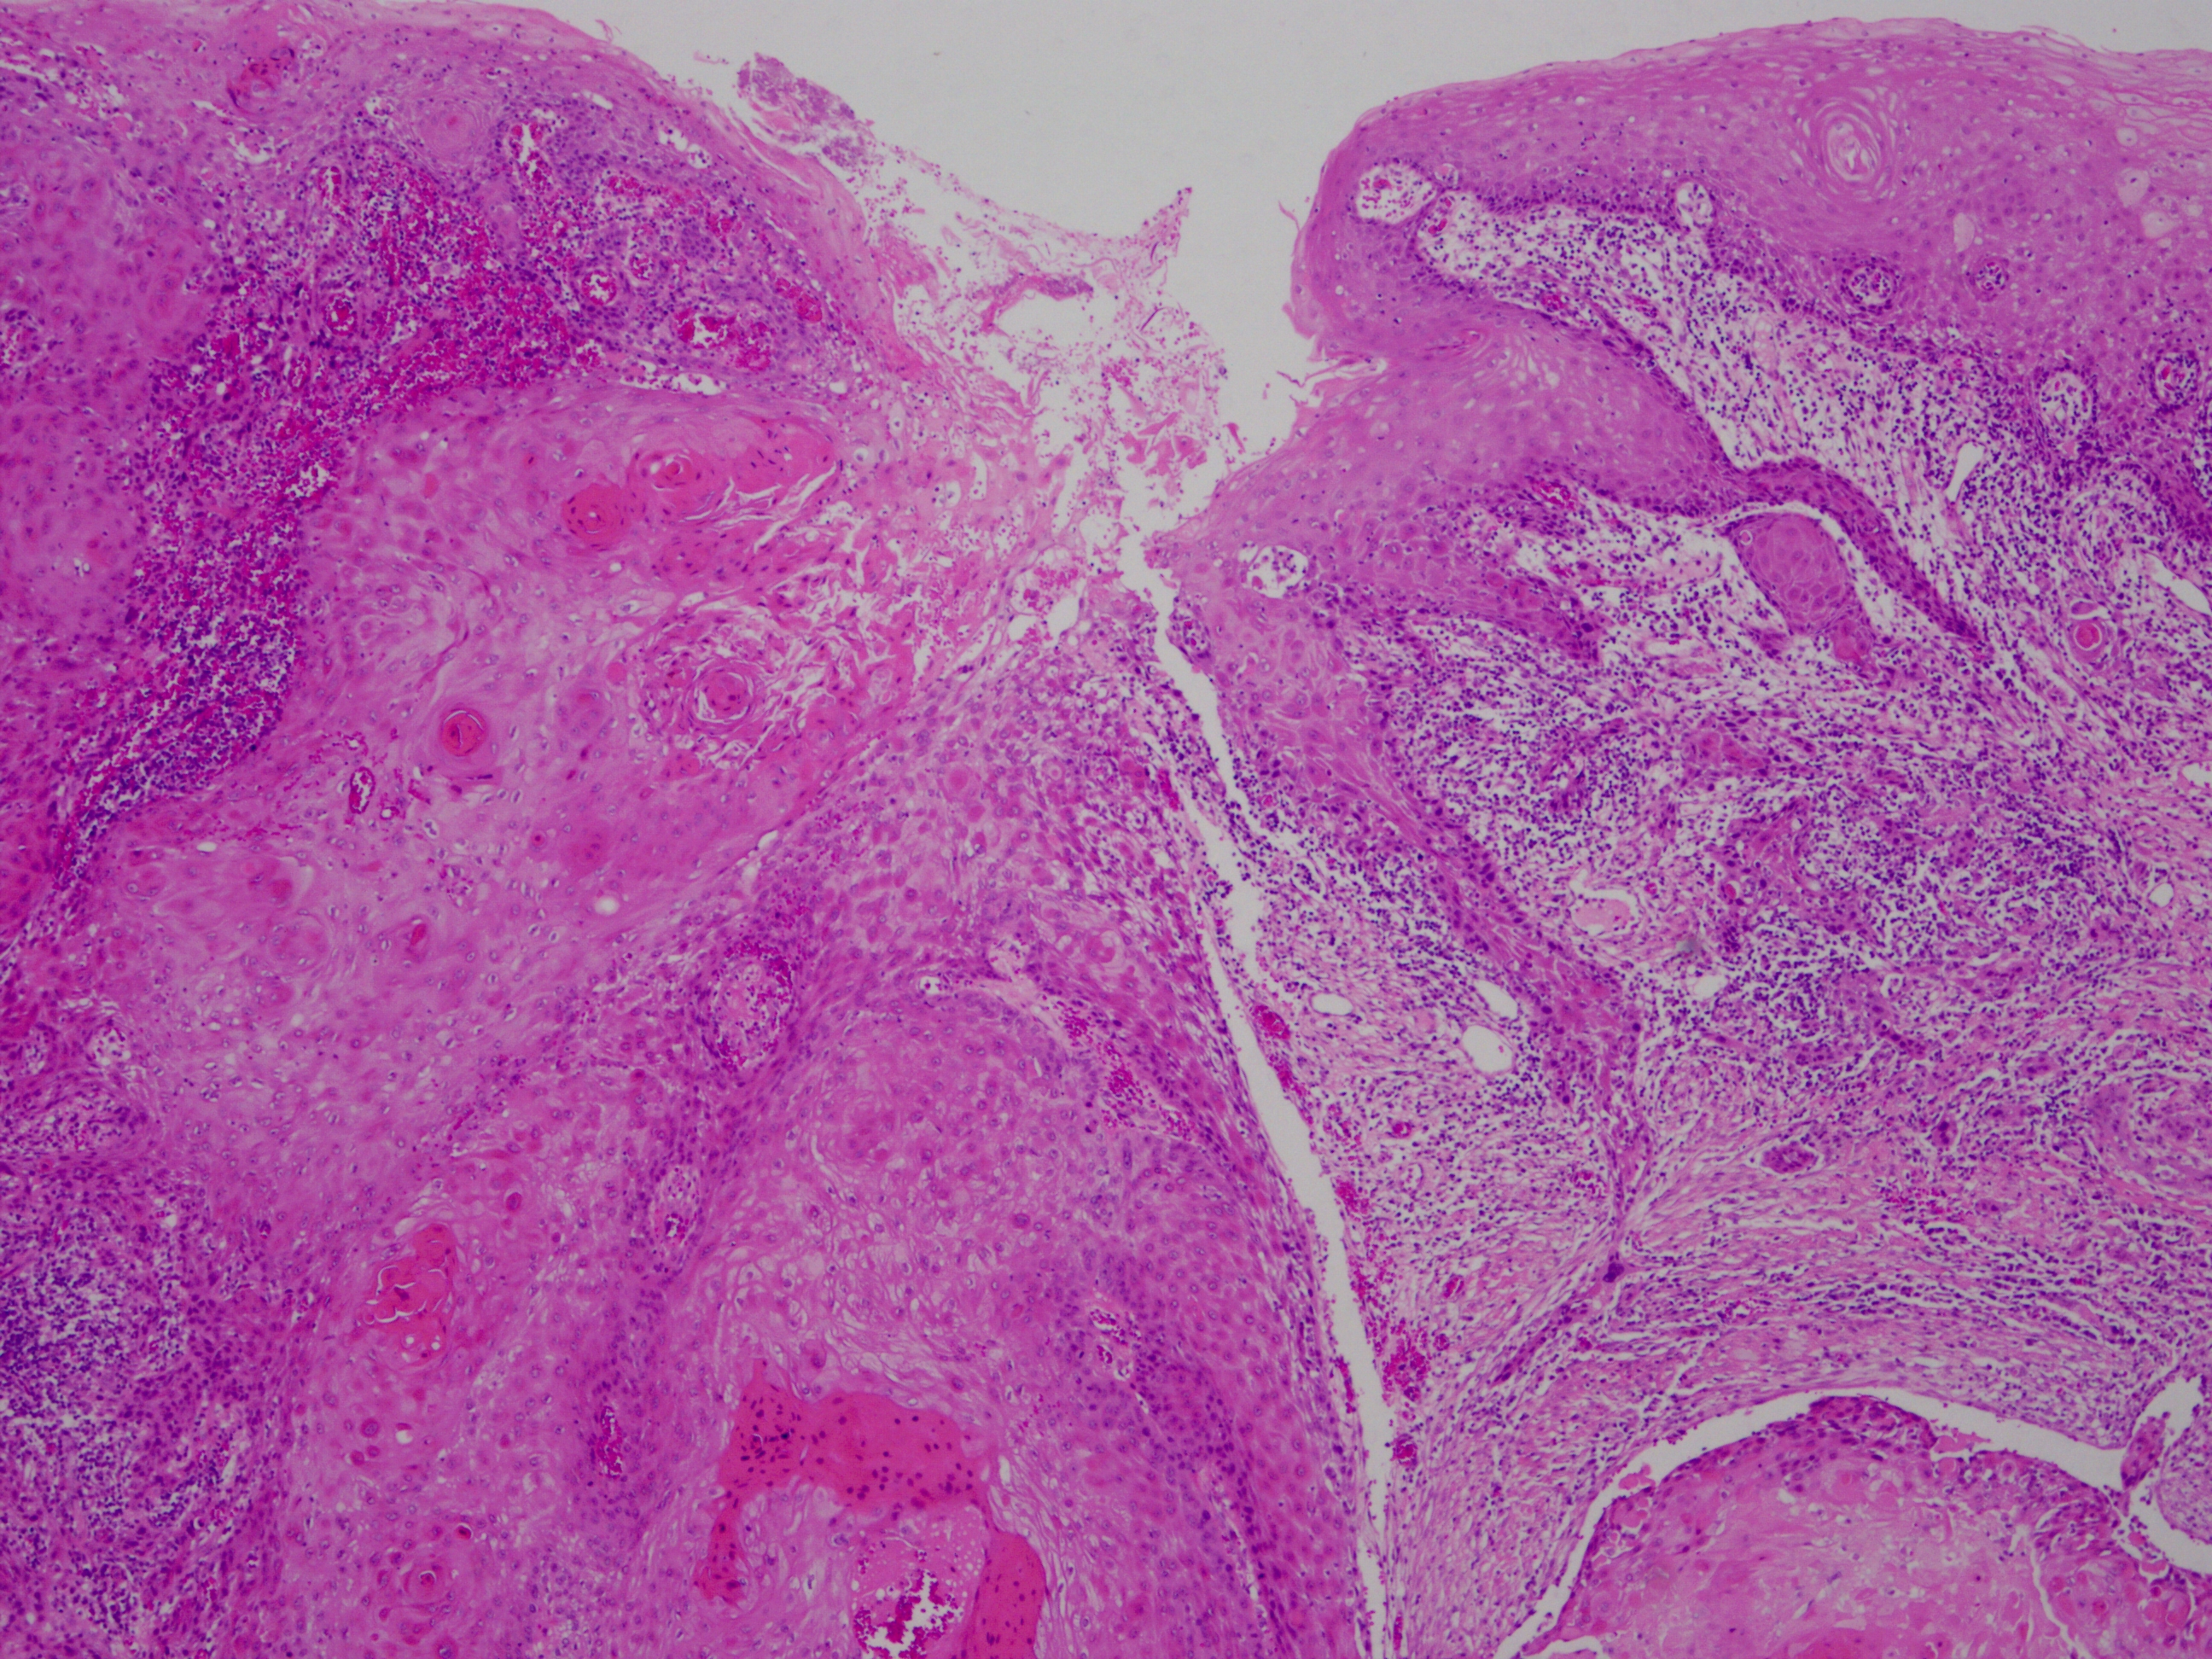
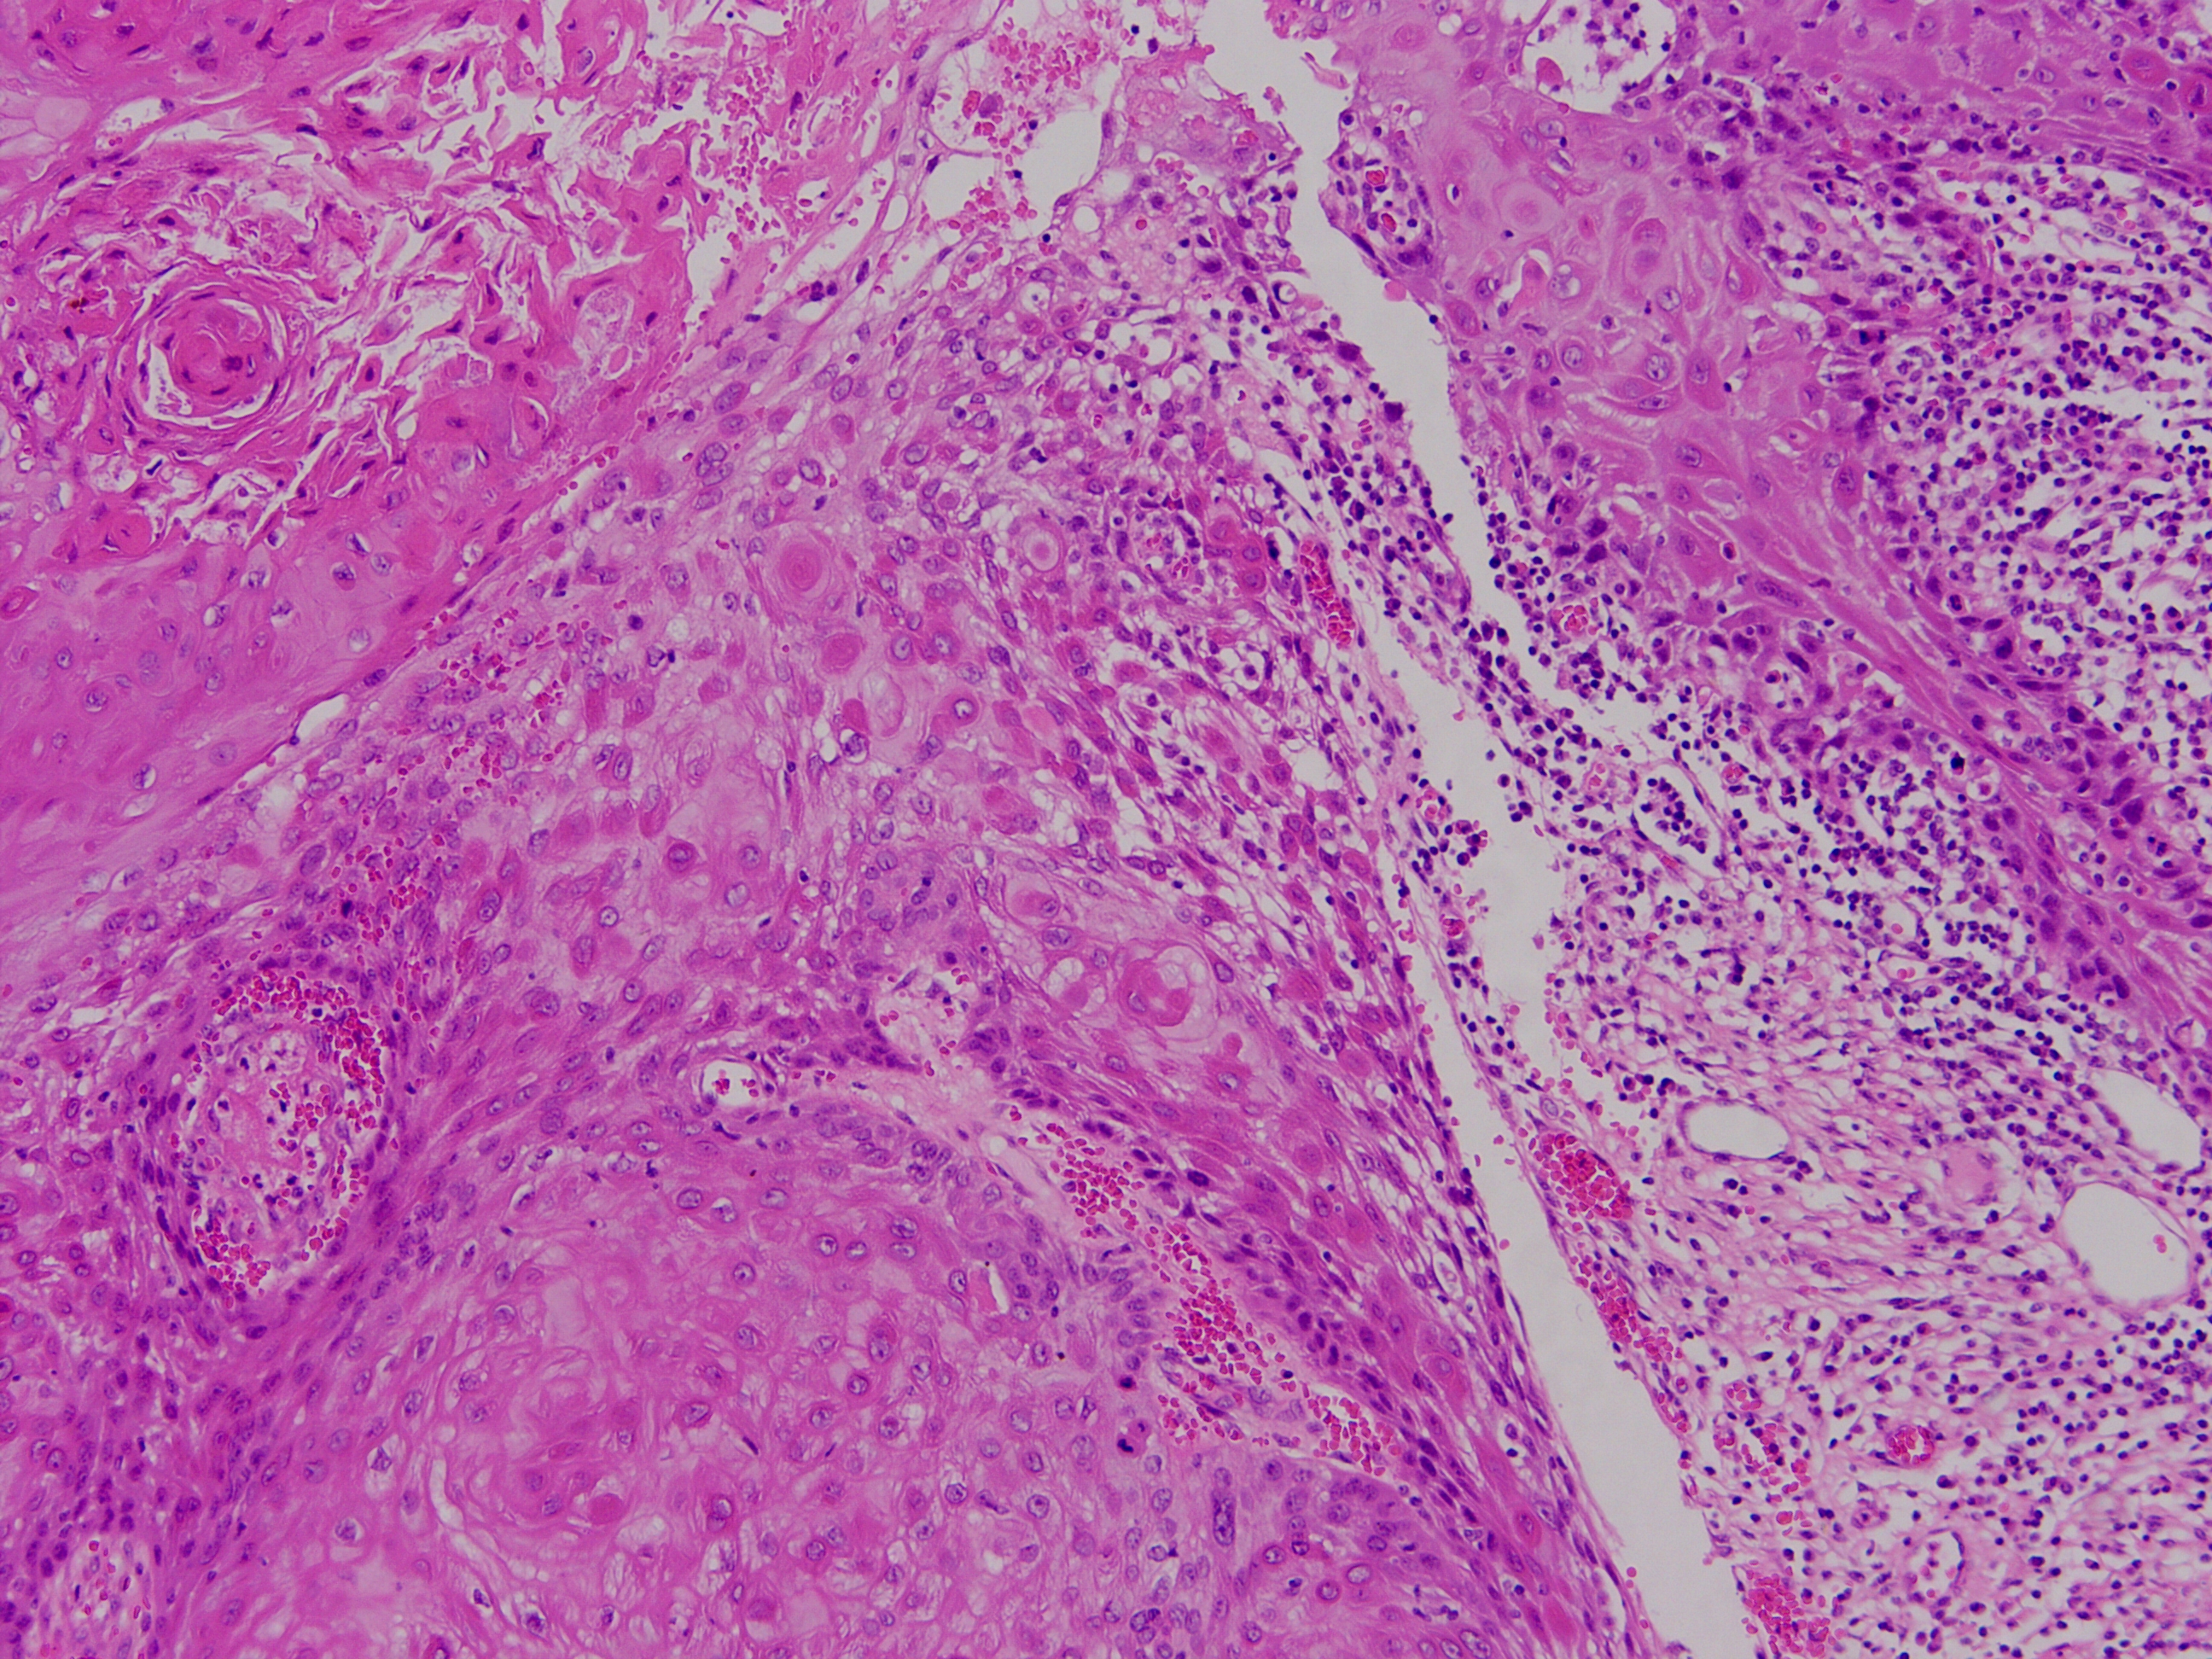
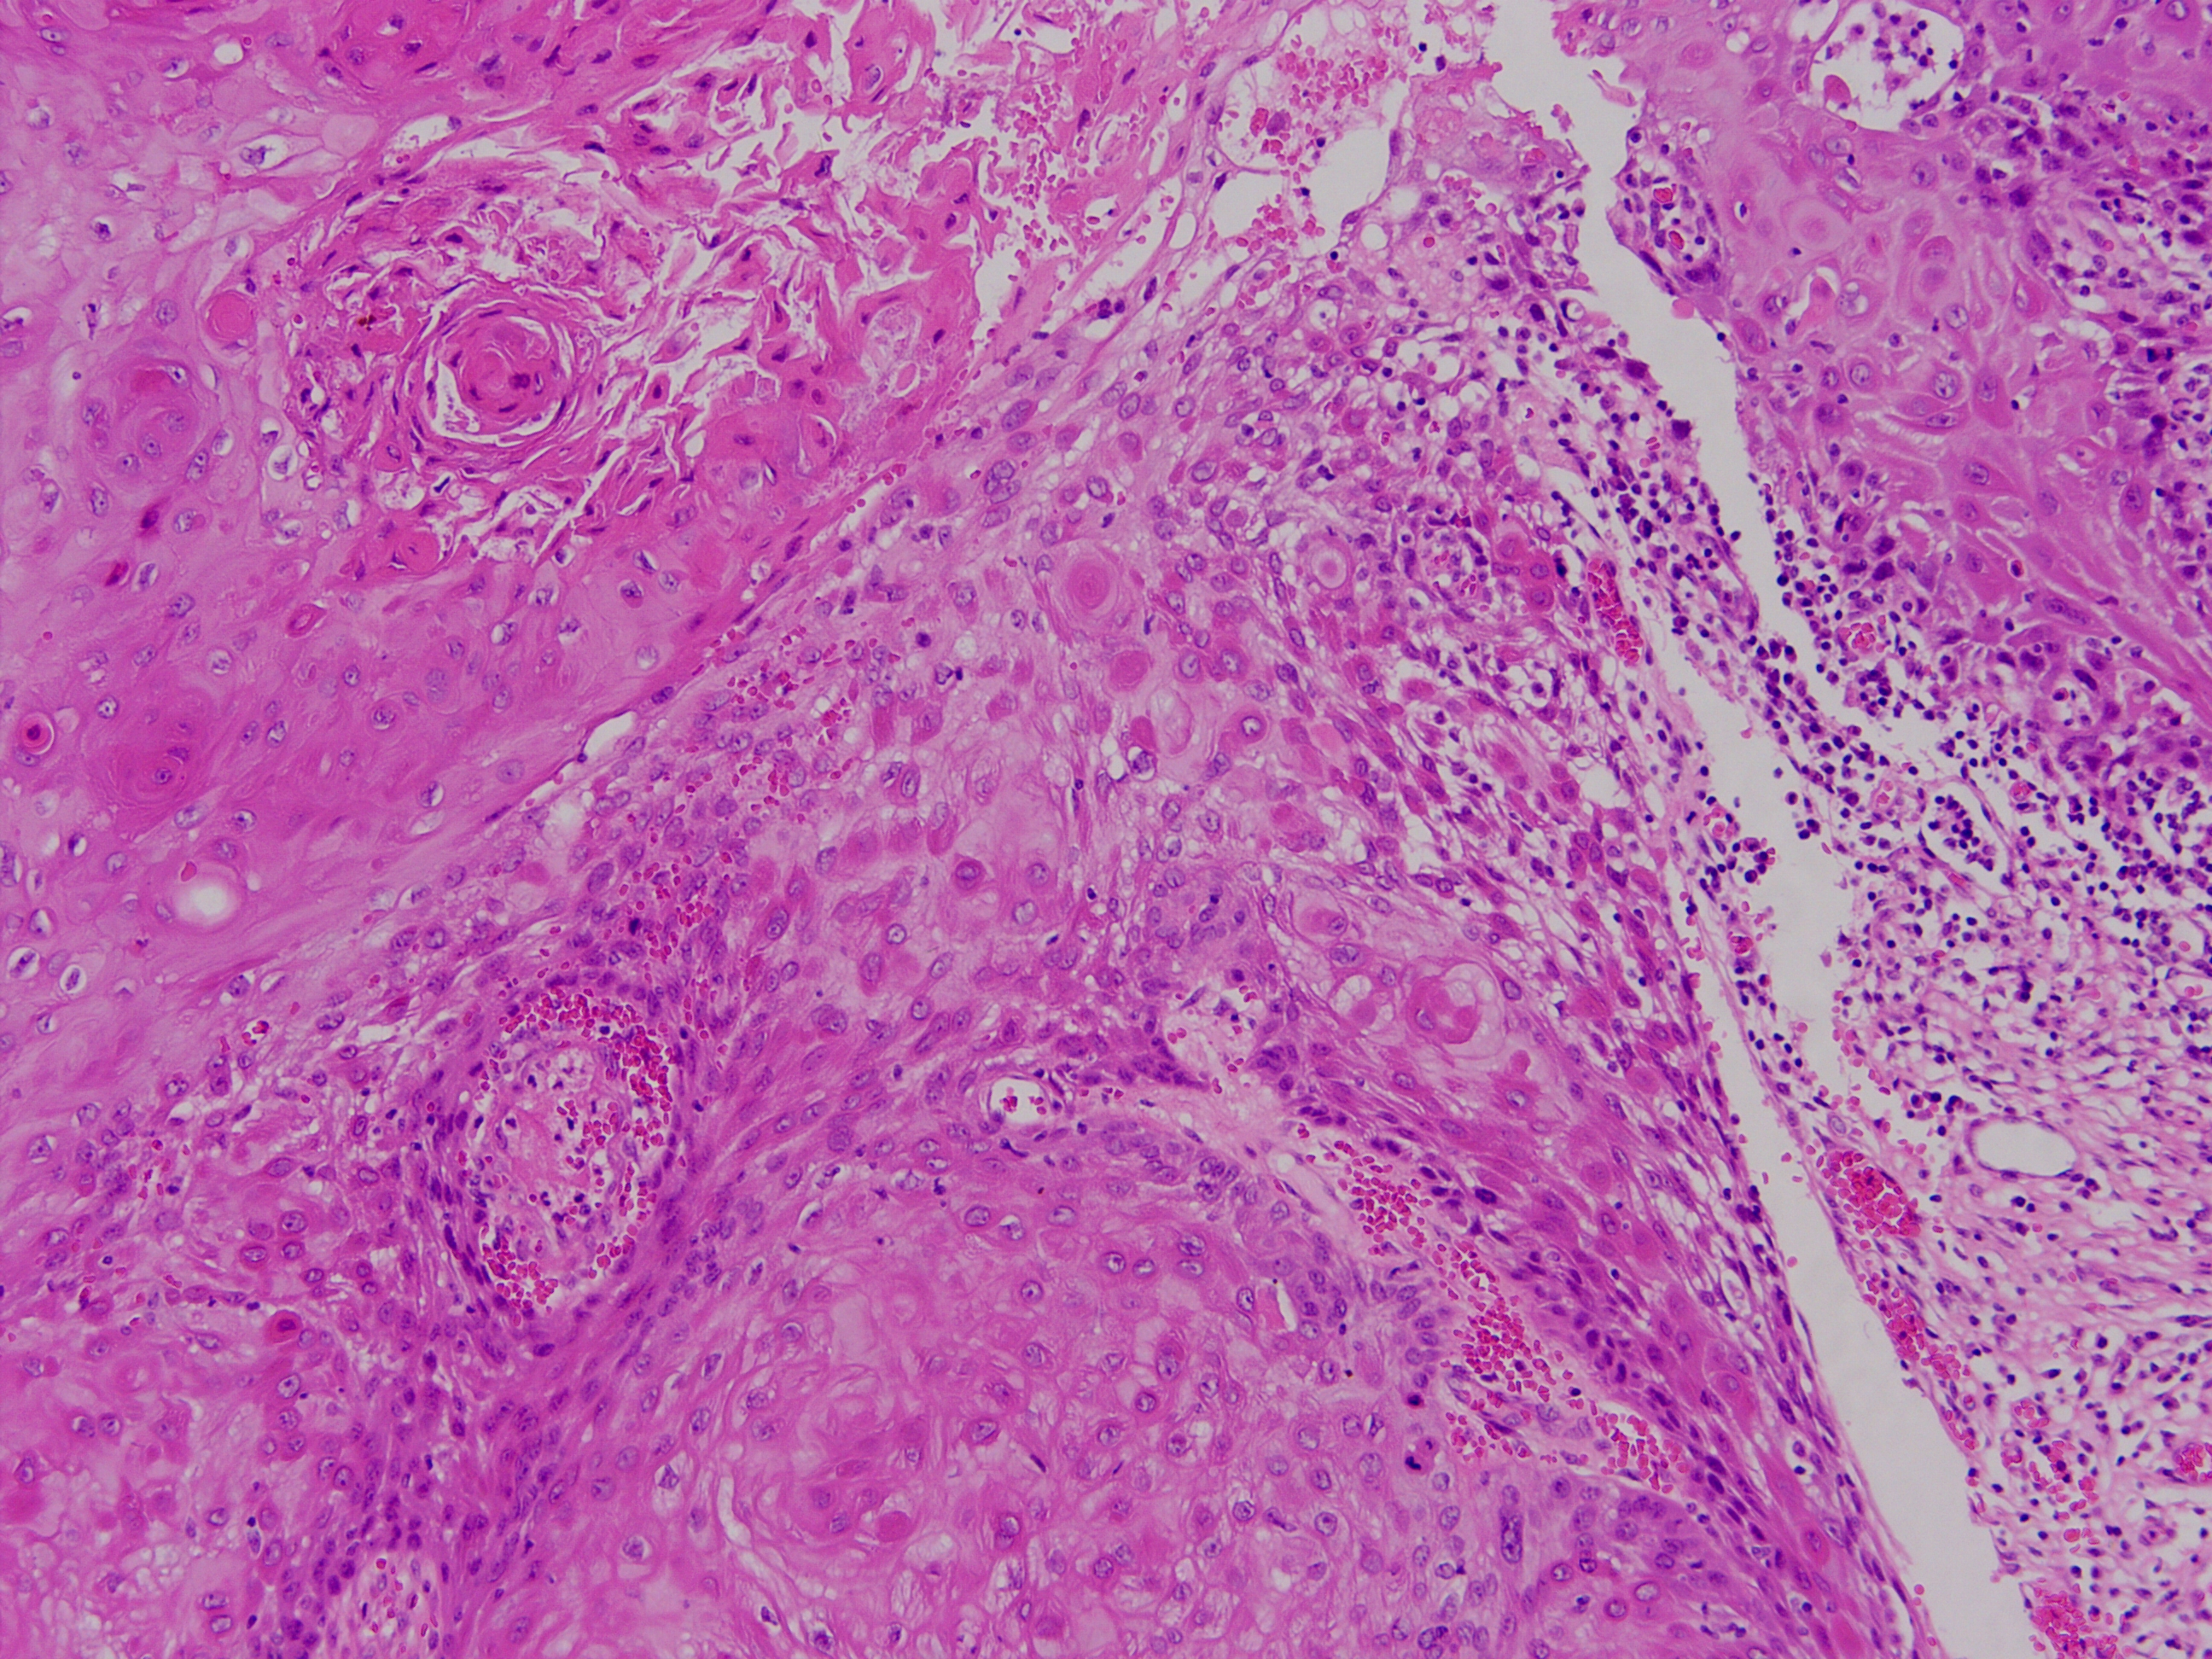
Hematoxylin and eosin section from the tongue, with the tumor photographed through the microscope.
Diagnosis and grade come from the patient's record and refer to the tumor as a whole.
Pathology gave a diagnosis of well differentiated squamous cell carcinoma (G1).